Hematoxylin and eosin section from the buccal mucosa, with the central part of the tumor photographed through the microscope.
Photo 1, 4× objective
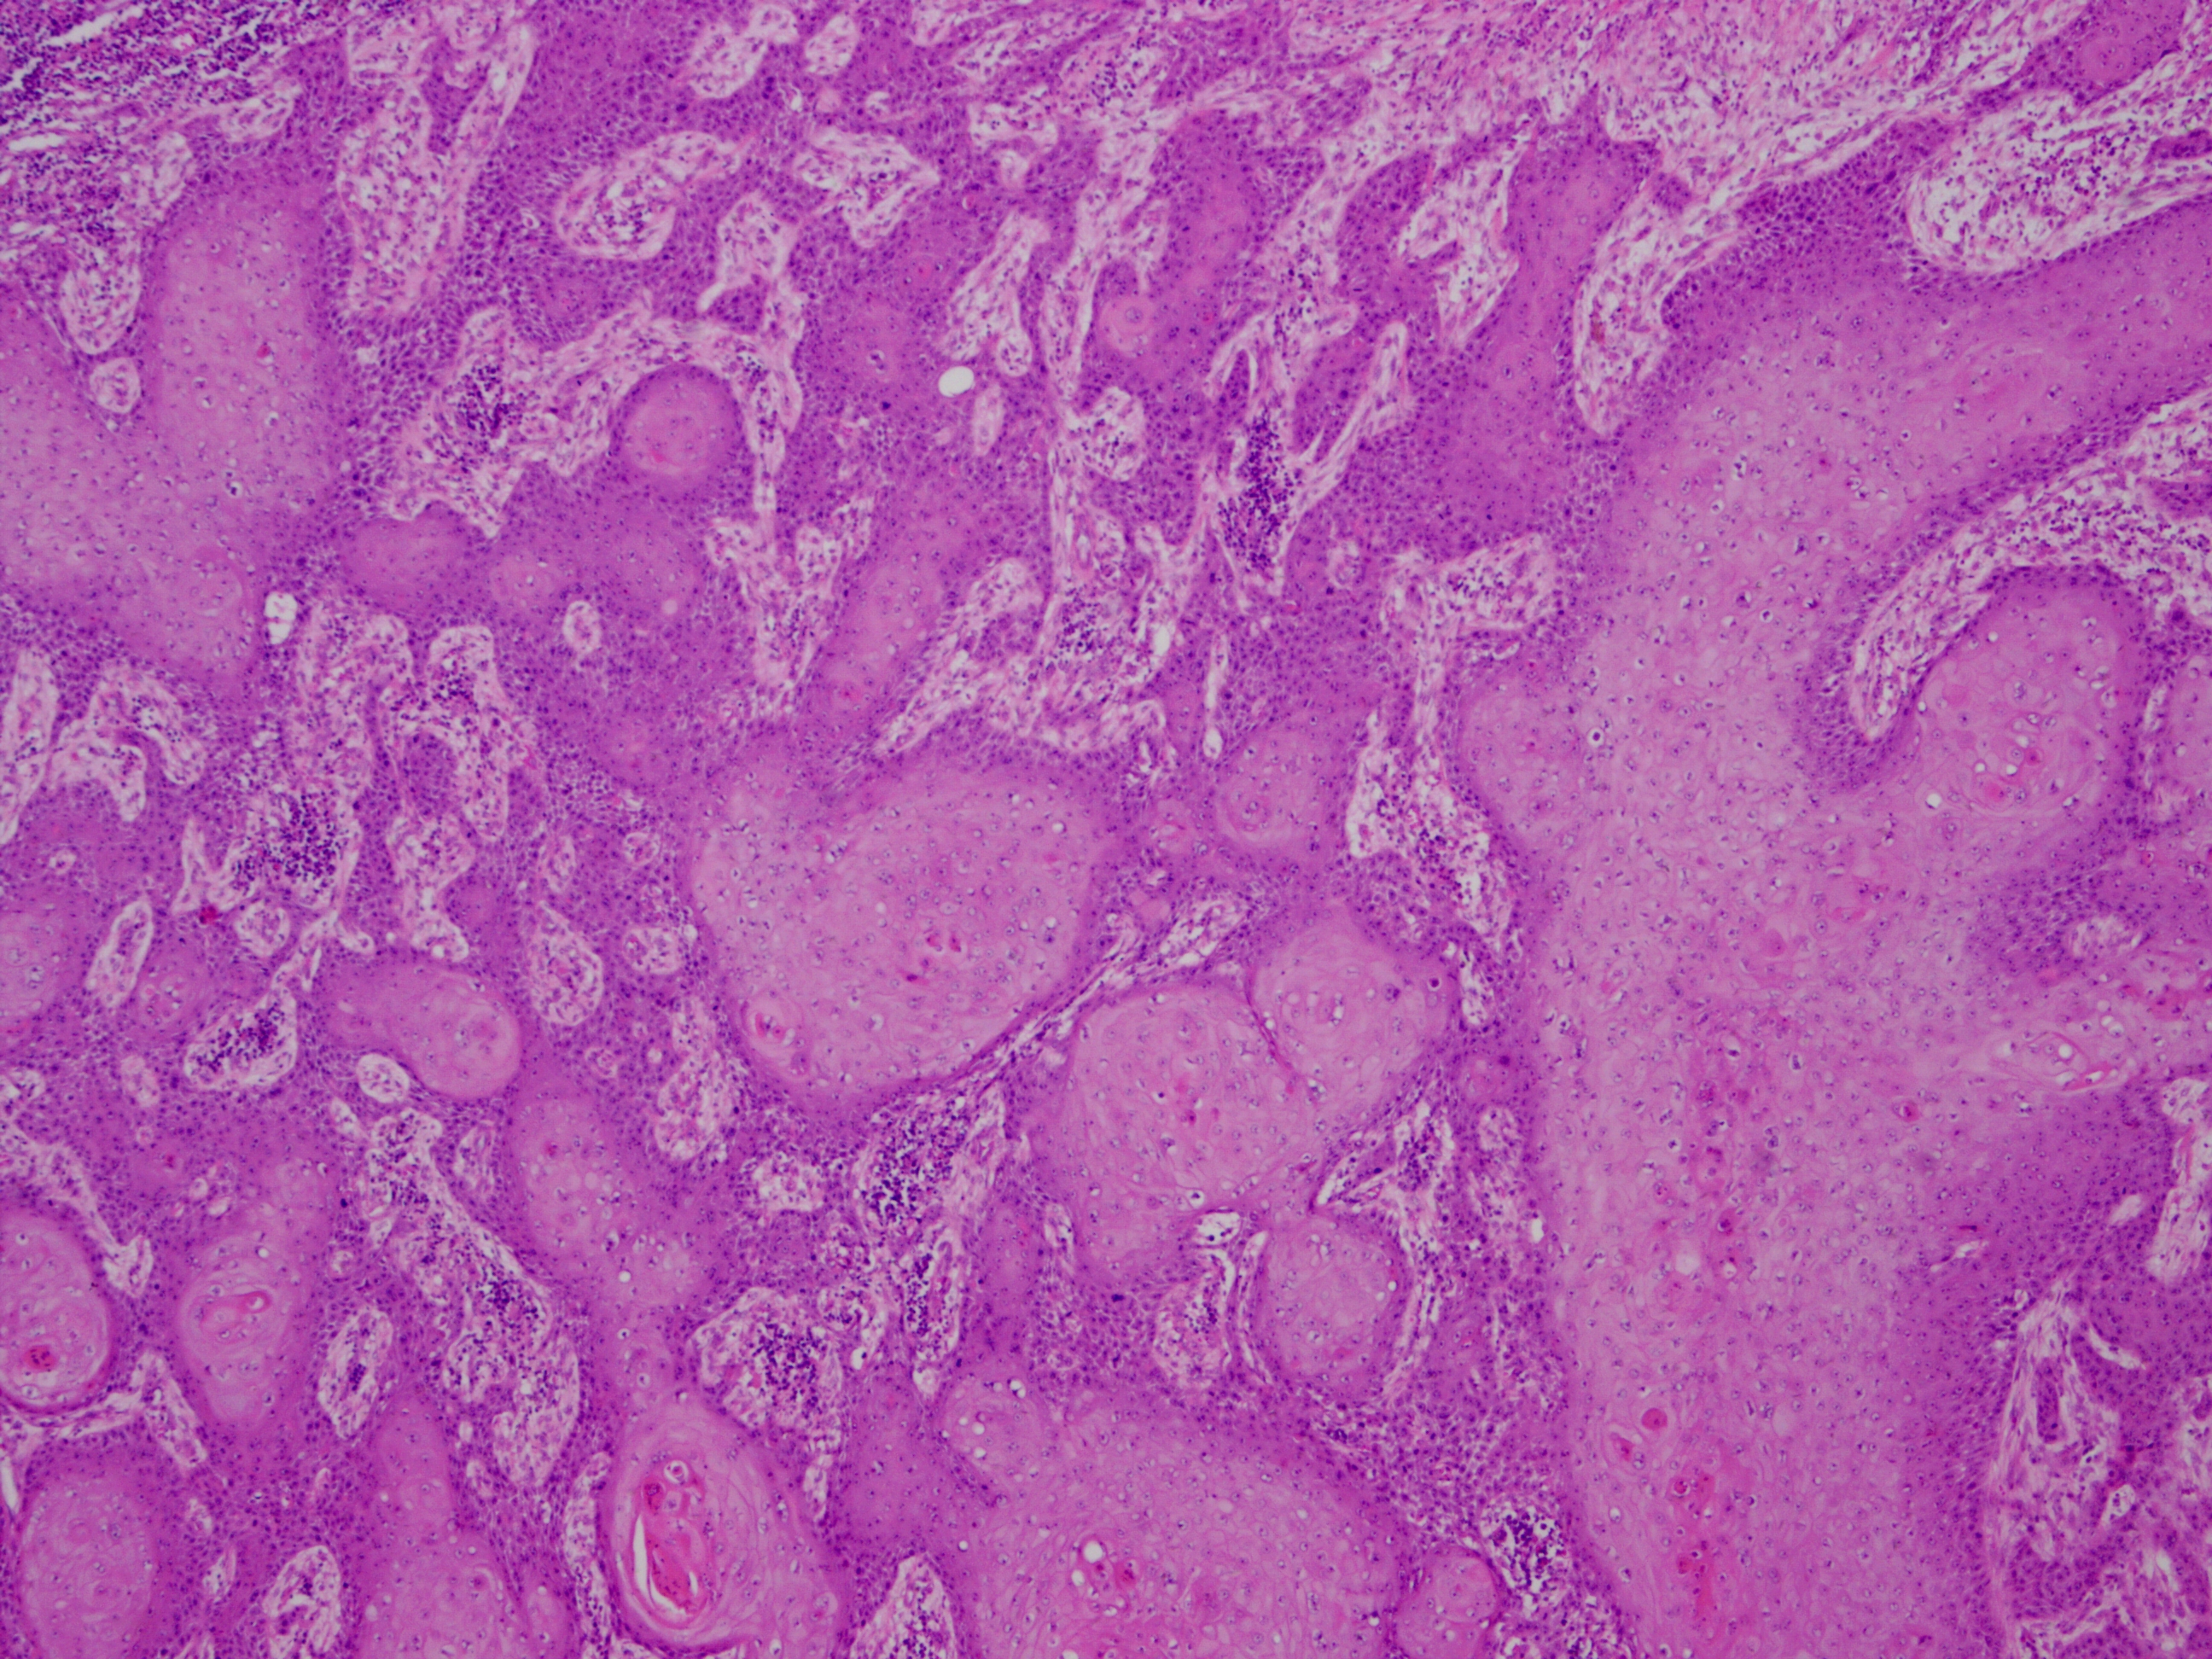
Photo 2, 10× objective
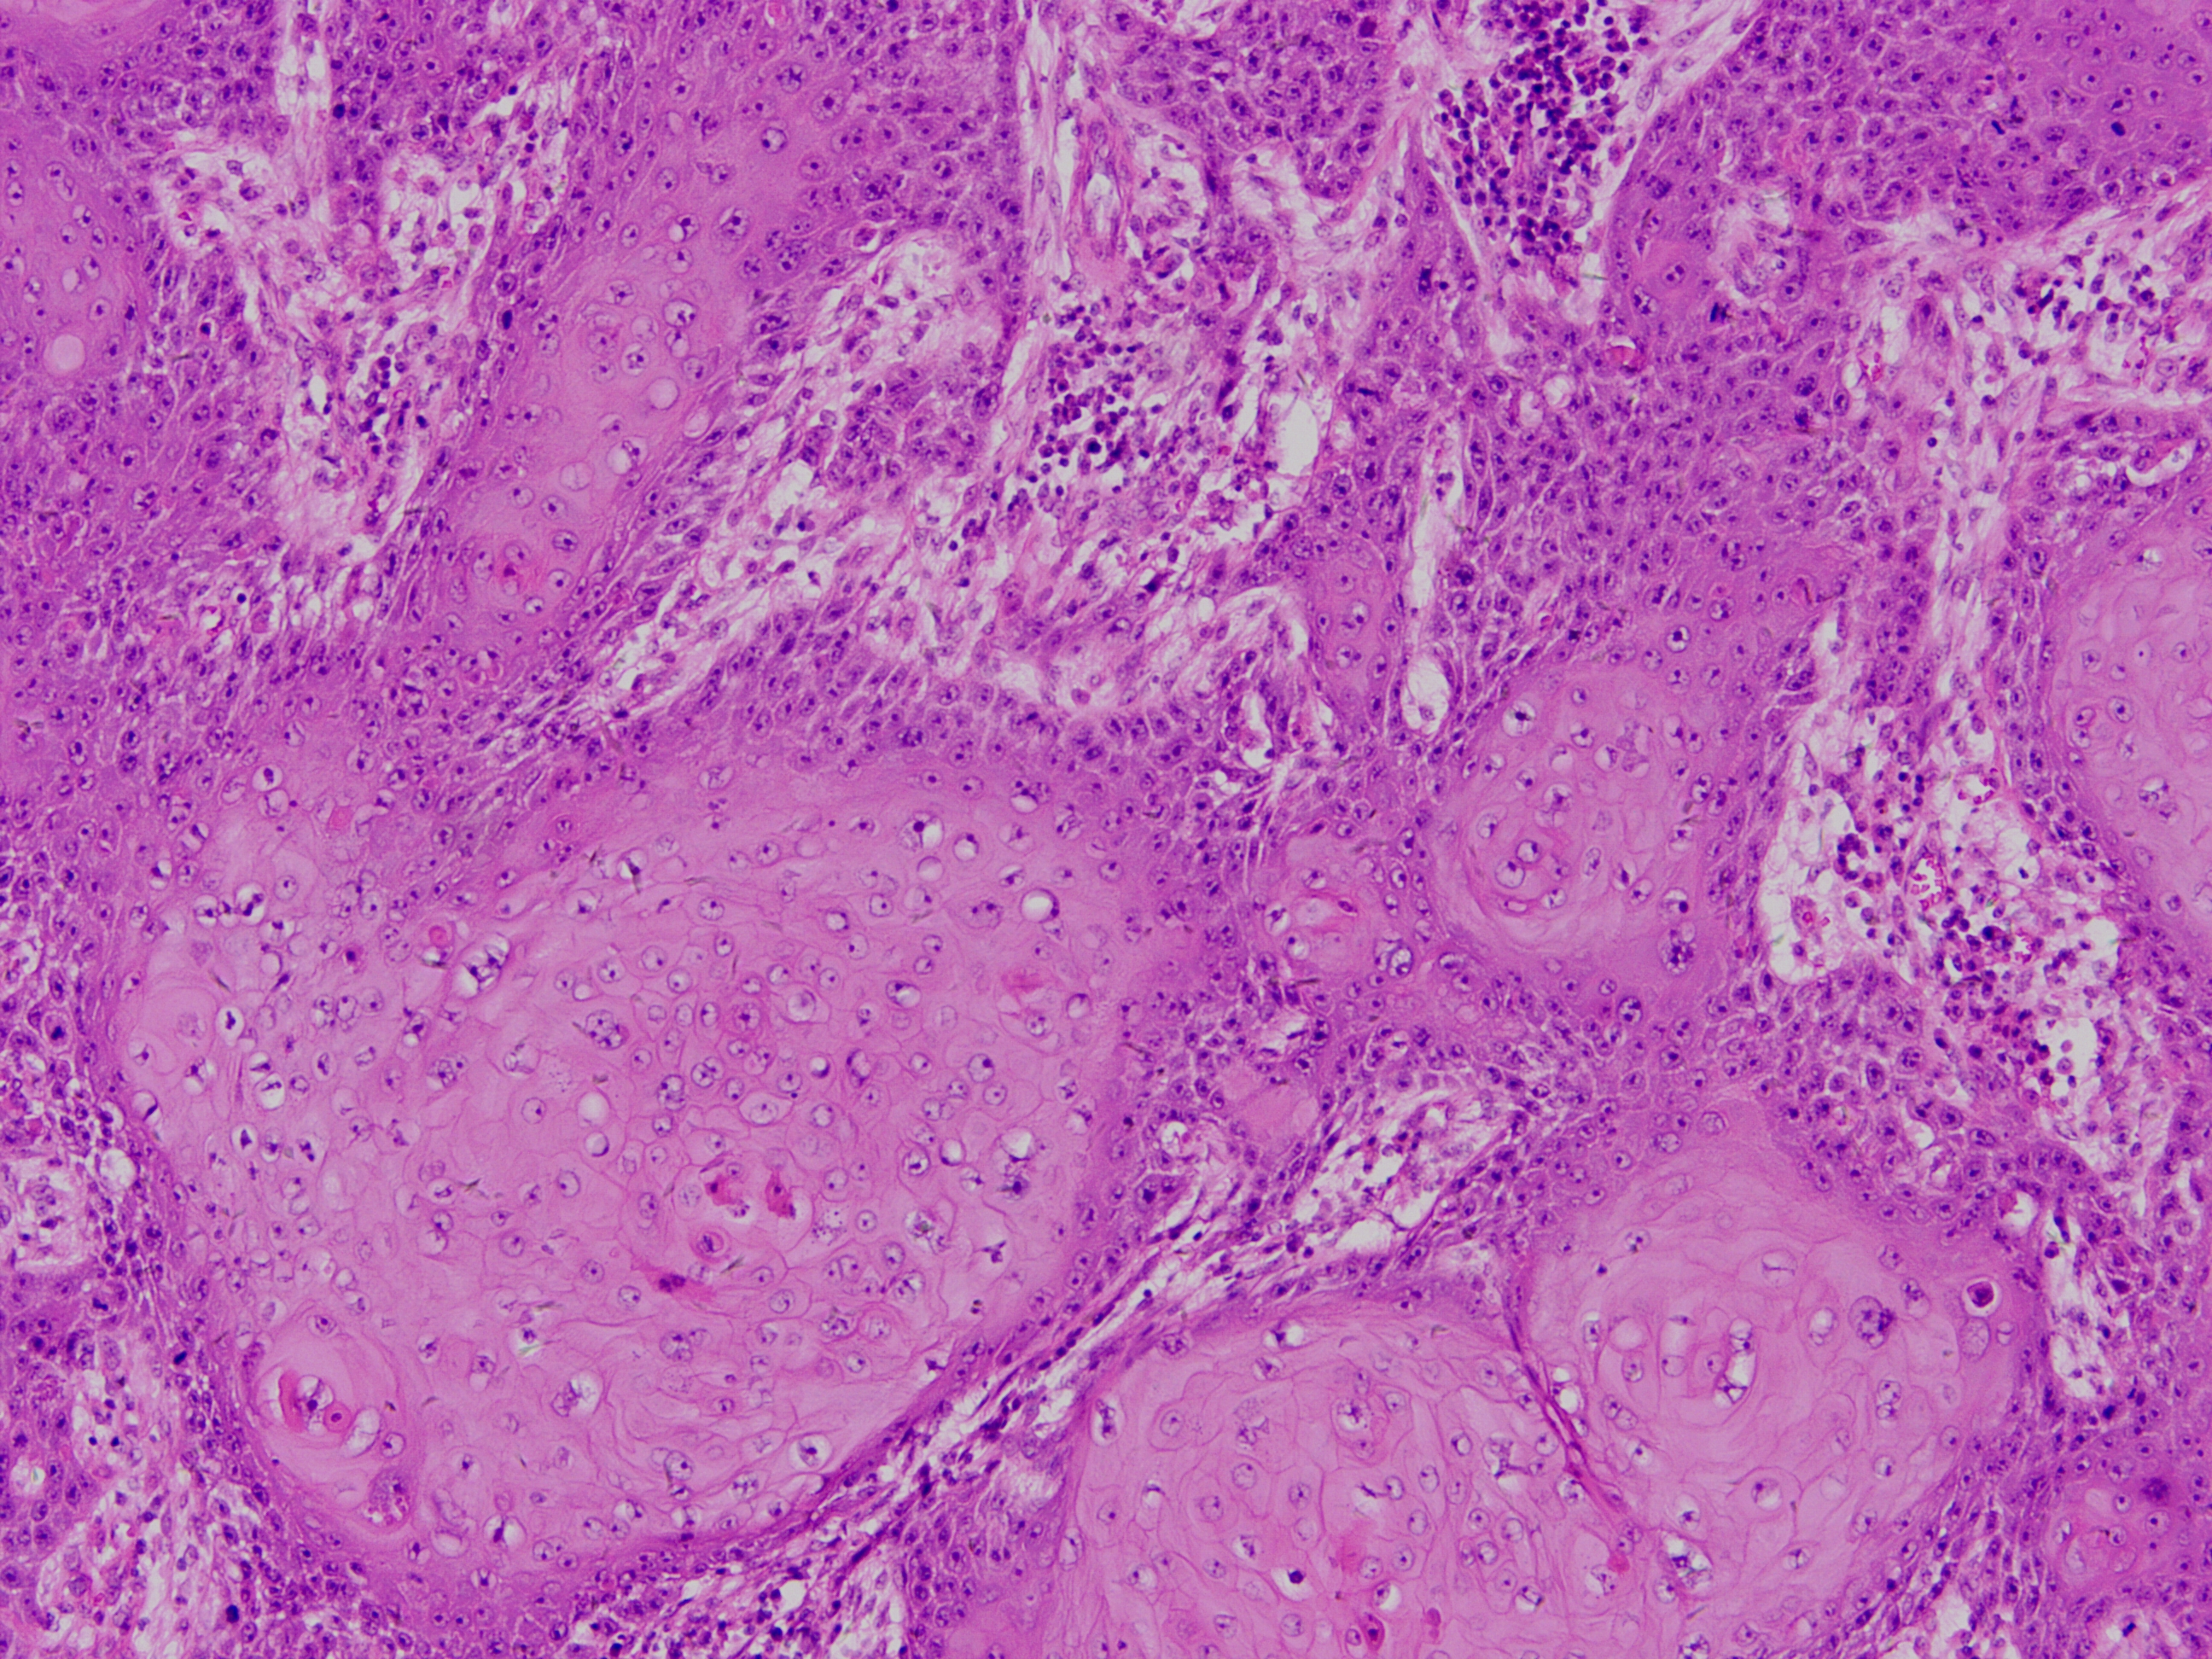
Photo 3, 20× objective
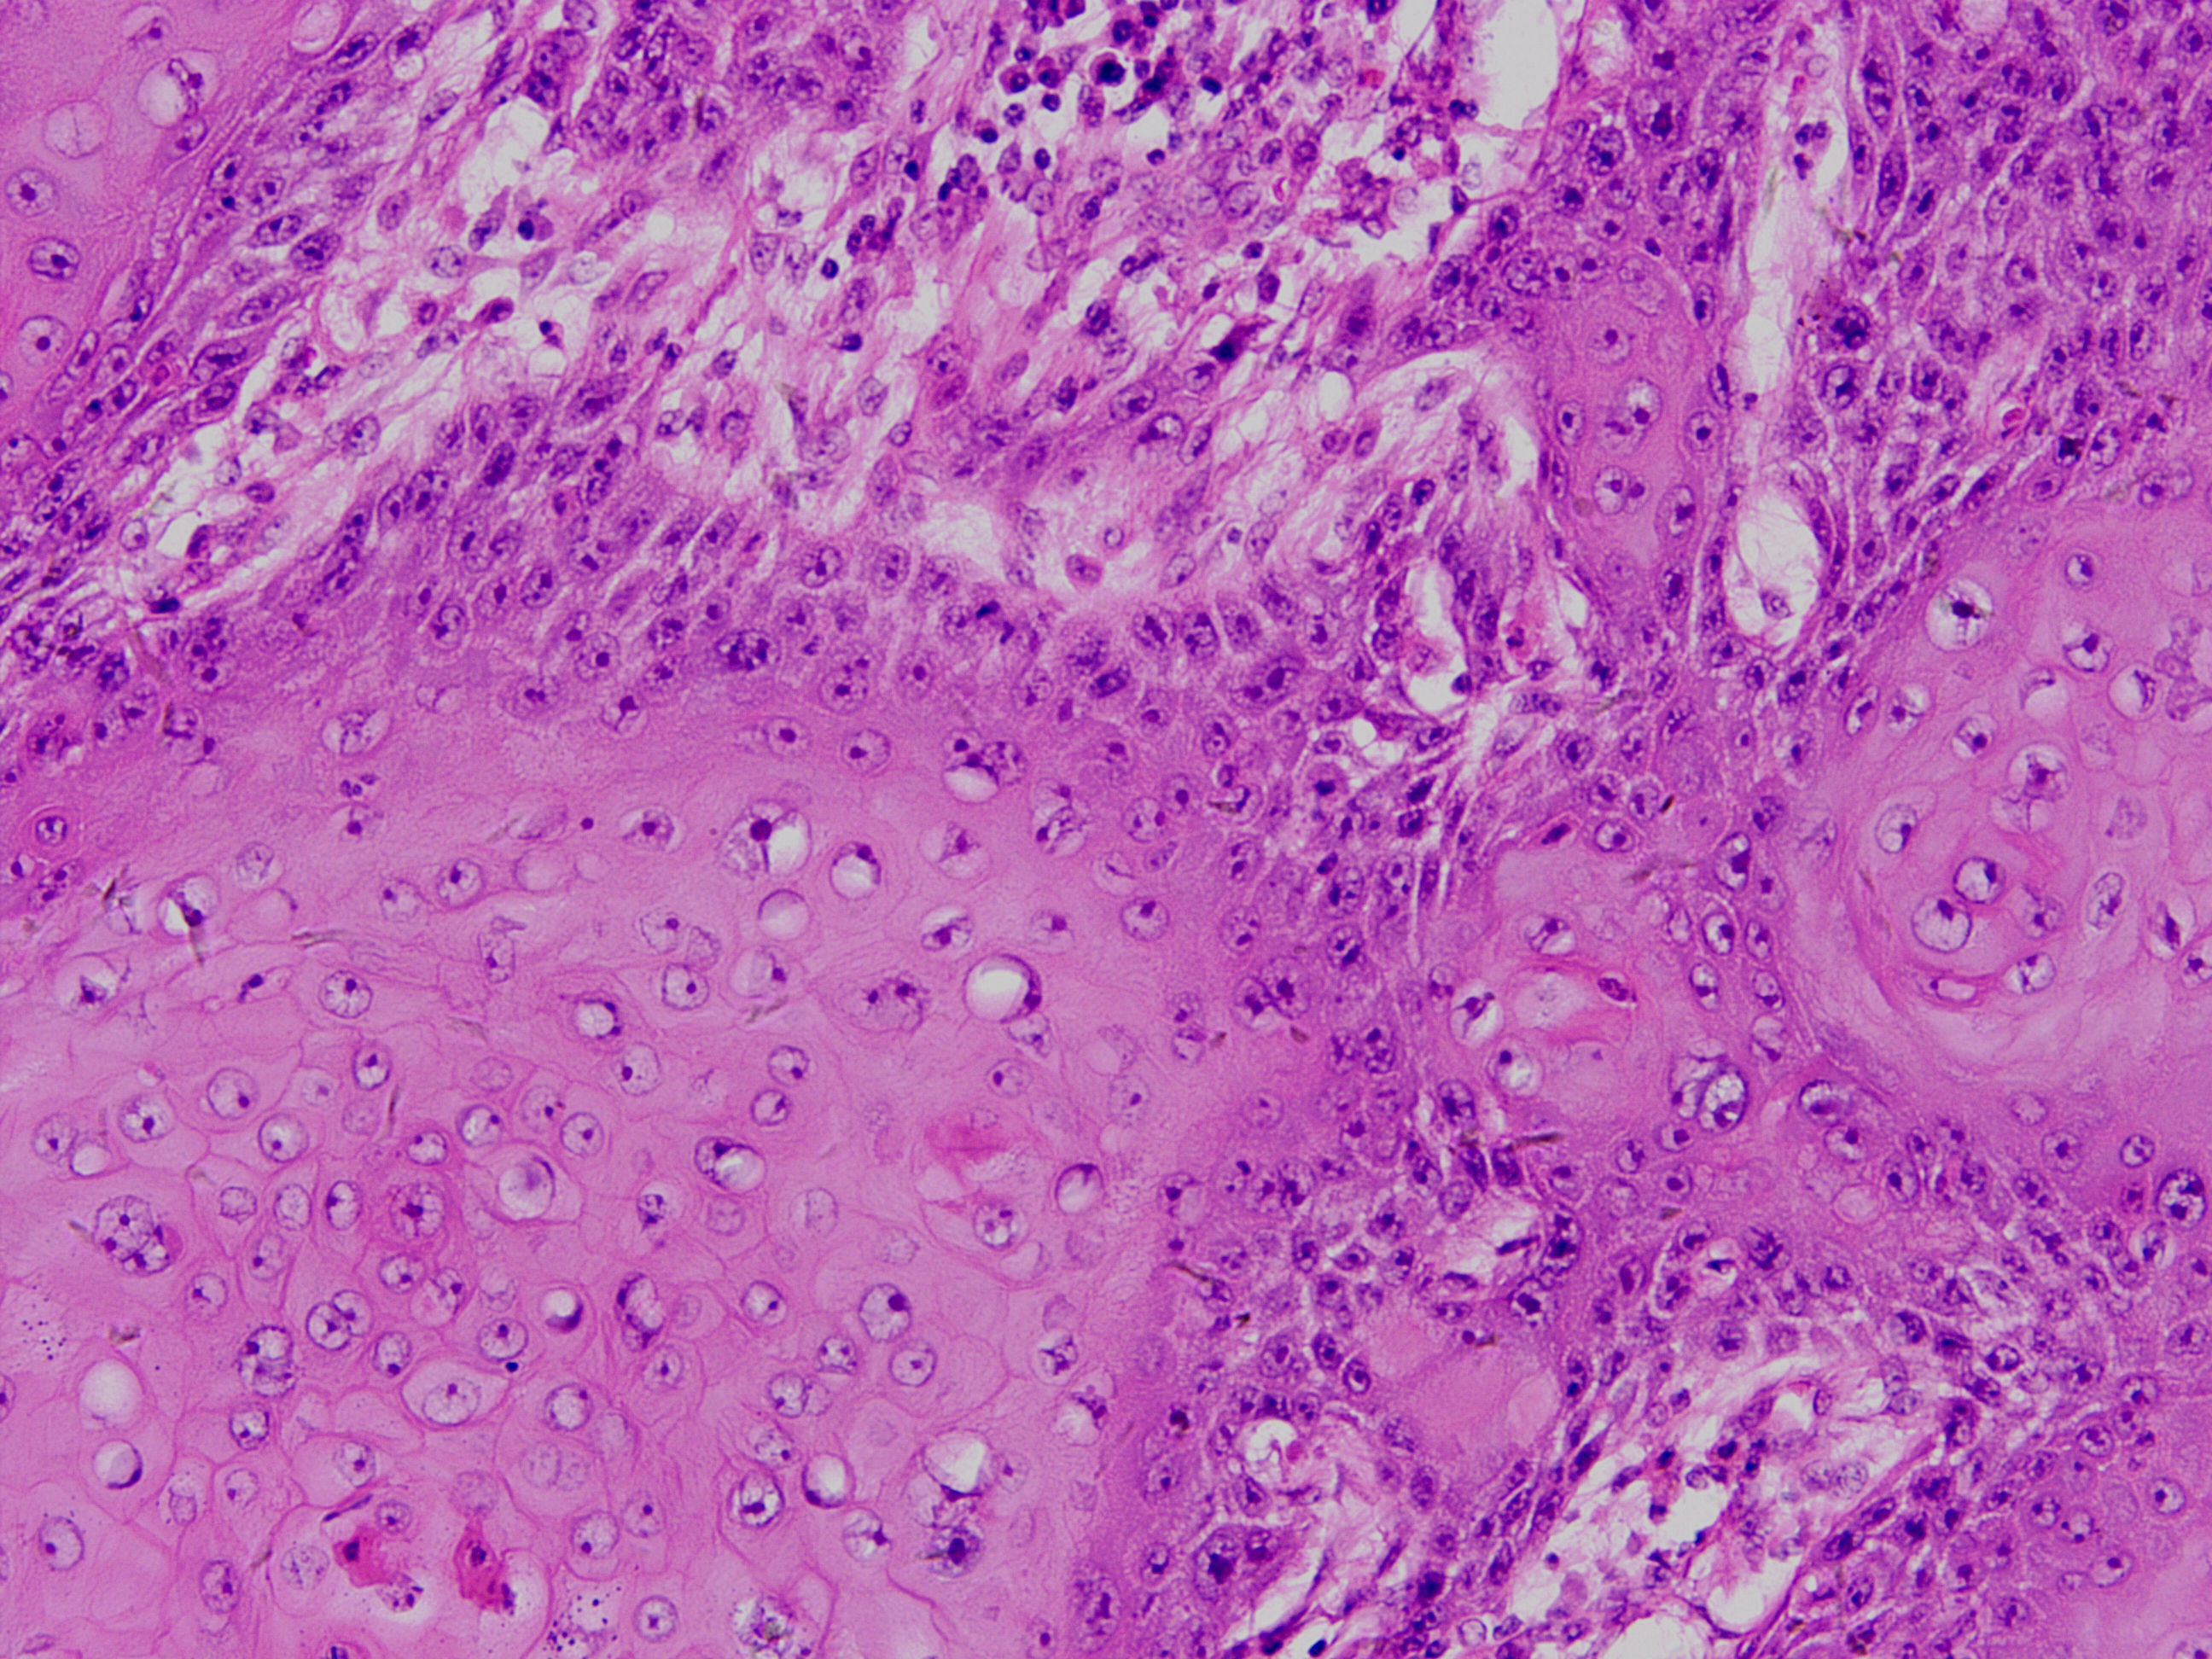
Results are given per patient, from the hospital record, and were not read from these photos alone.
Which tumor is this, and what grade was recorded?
Oral squamous cell carcinoma, well differentiated.
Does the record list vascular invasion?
No, none was recorded.
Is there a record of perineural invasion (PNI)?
No, none was recorded.
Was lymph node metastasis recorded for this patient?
No.
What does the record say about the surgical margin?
Negative.